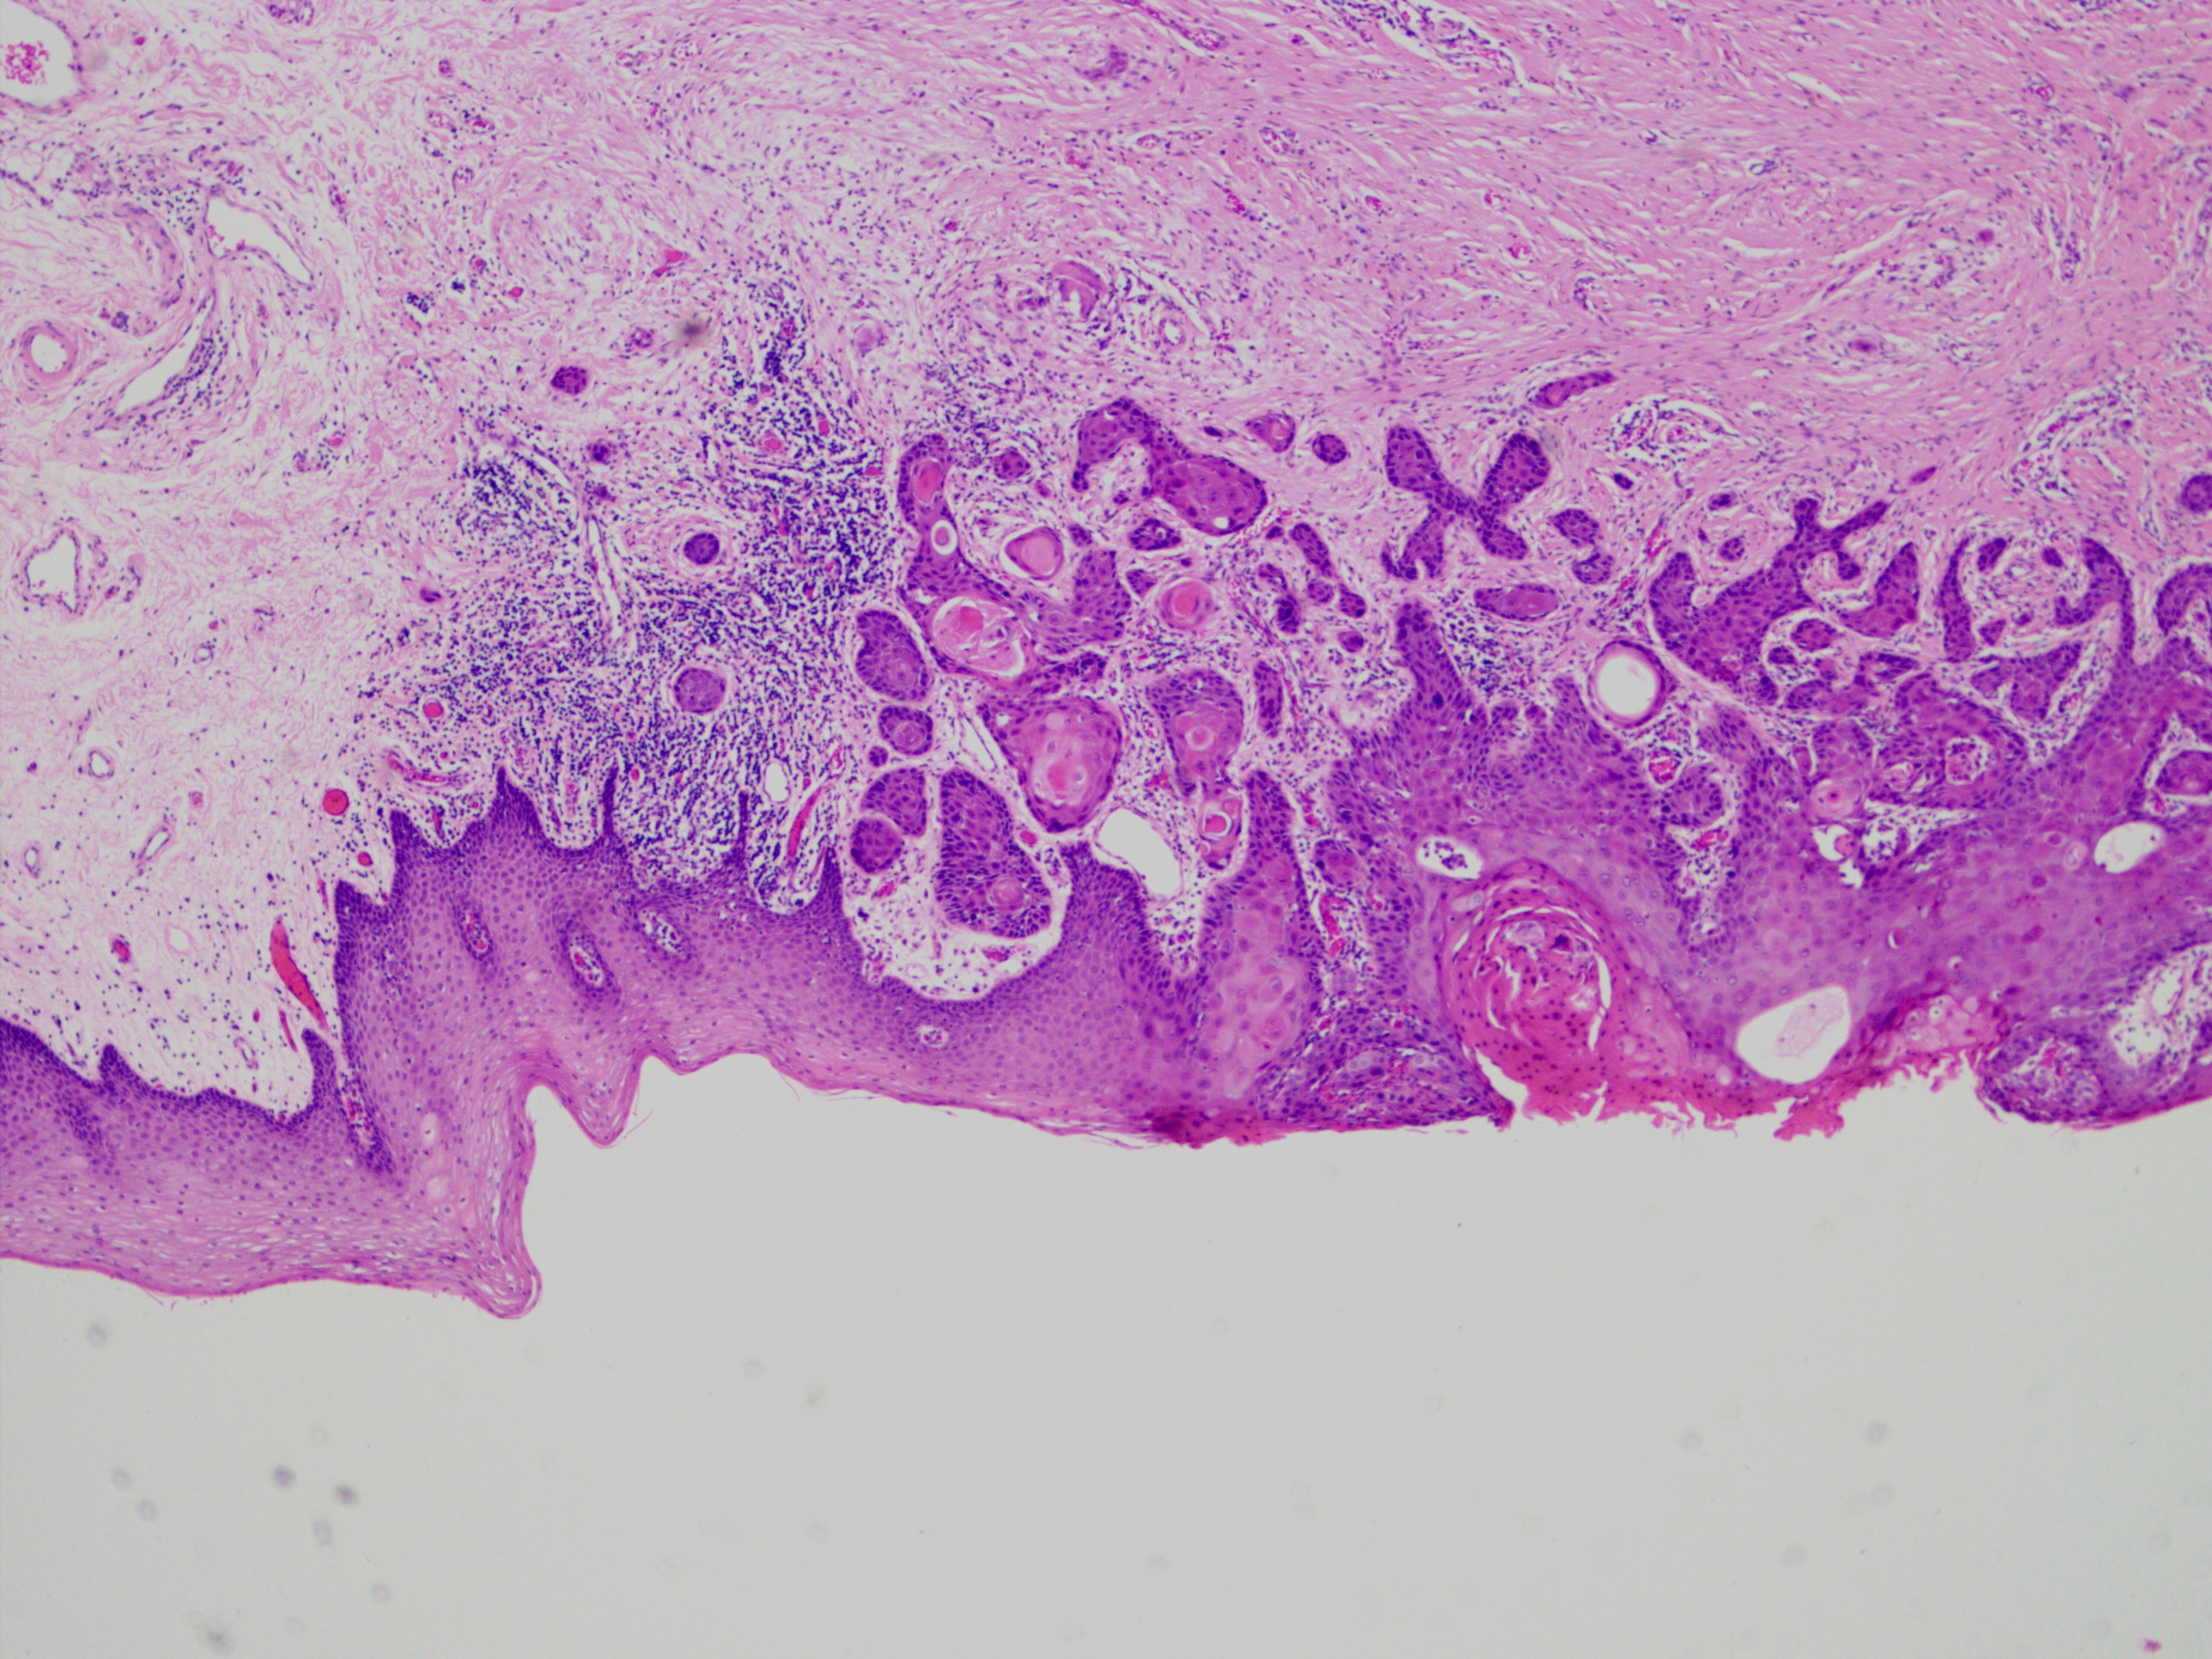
Image 1: H&E stain, 4× objective.
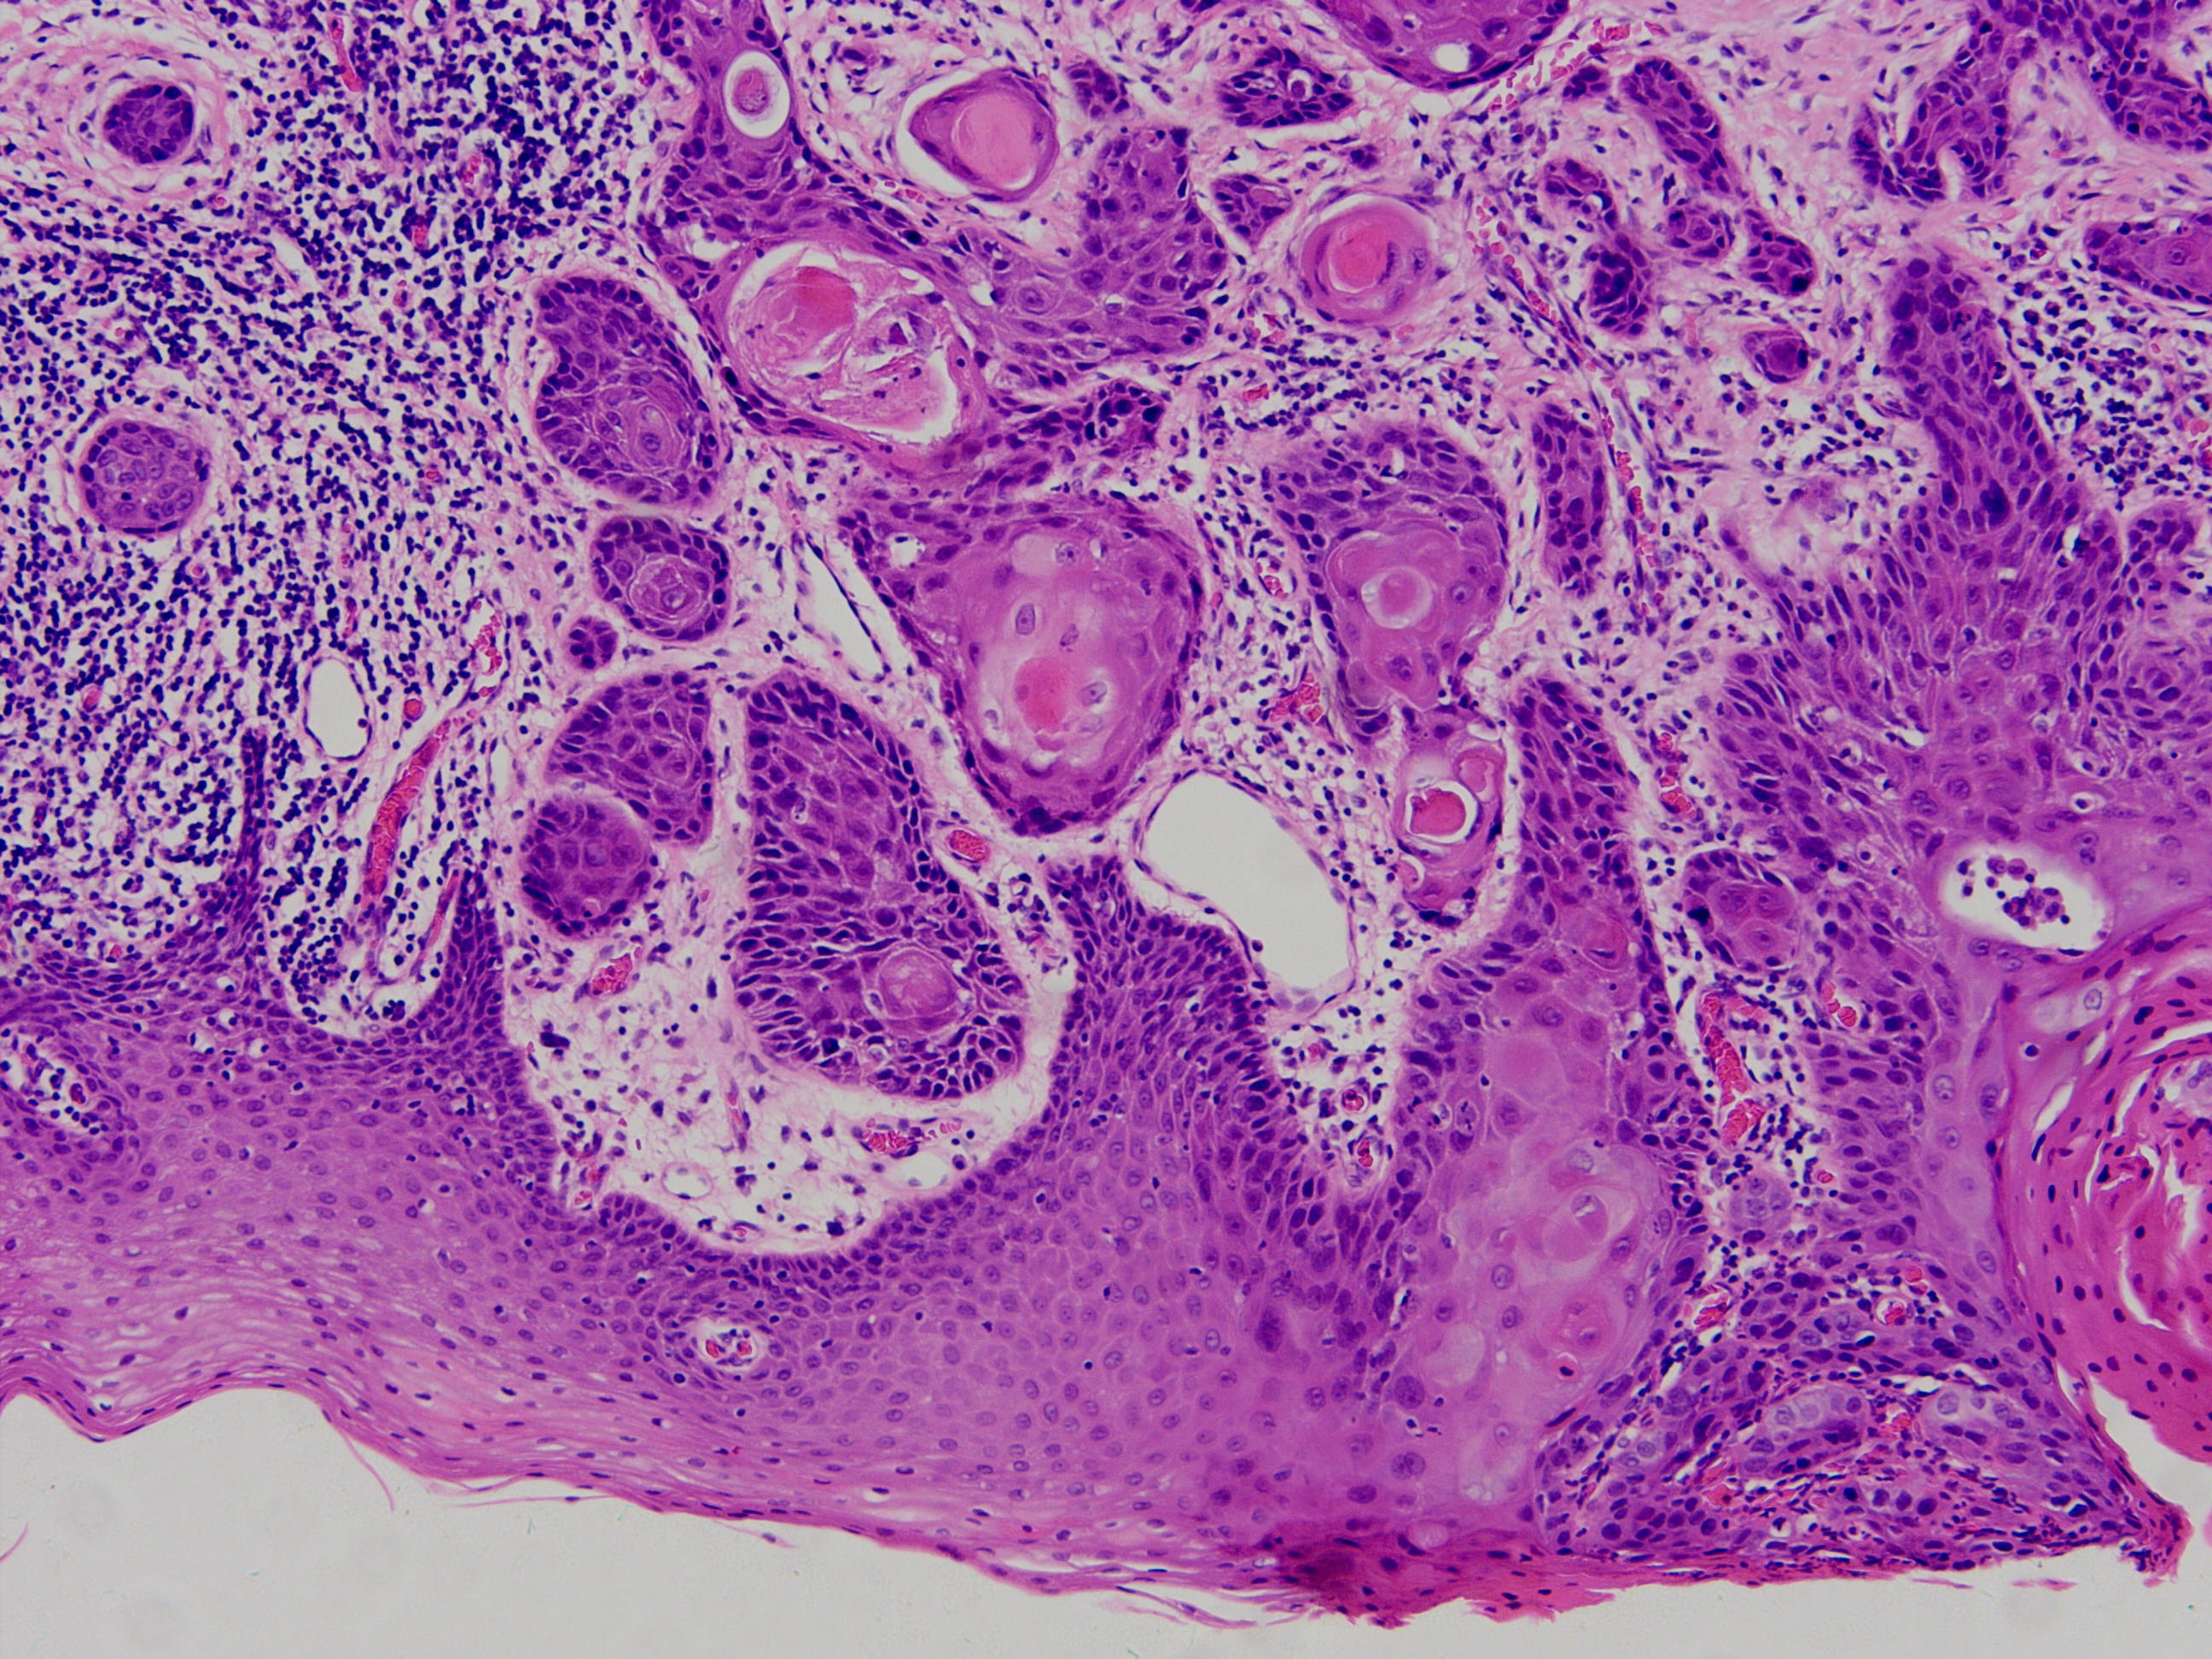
Image 2: H&E stain, 10× objective.
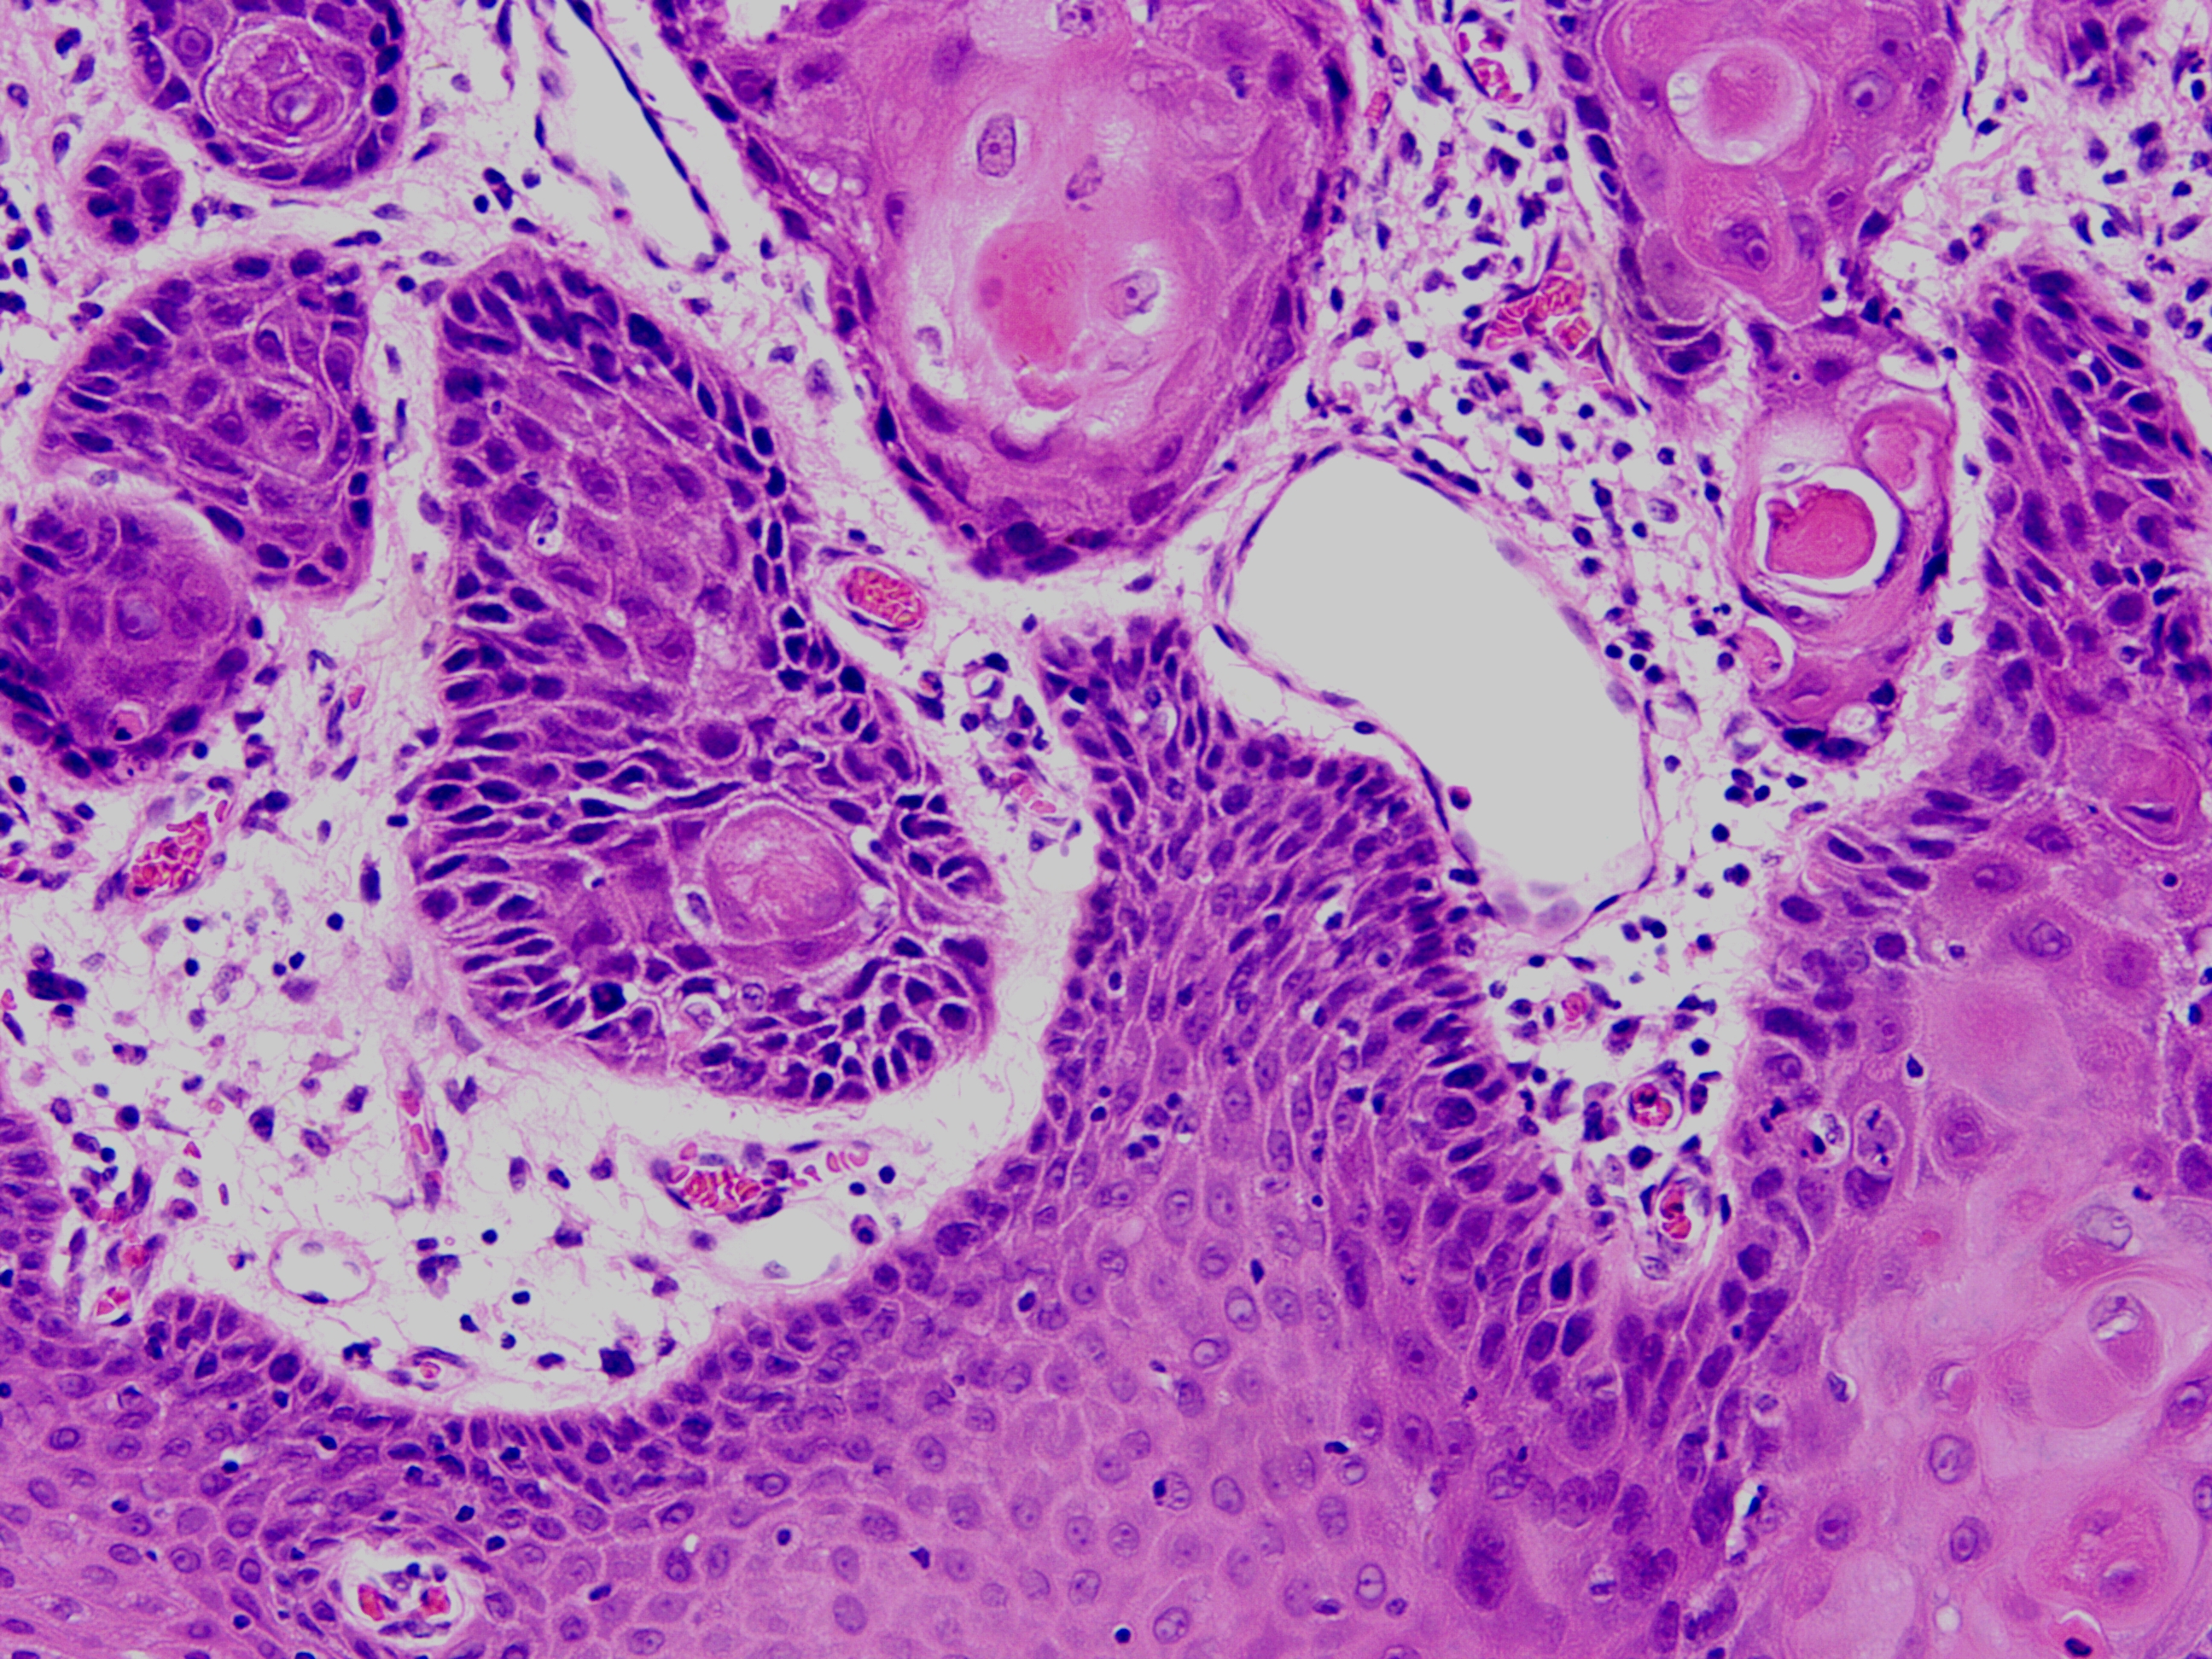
Image 3: H&E stain, 20× objective.
Light microscopy, hematoxylin and eosin stain, tissue from the tongue. In view is the lesion.
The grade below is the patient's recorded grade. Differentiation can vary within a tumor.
The tumor was diagnosed as squamous cell carcinoma (SCC), moderately differentiated.